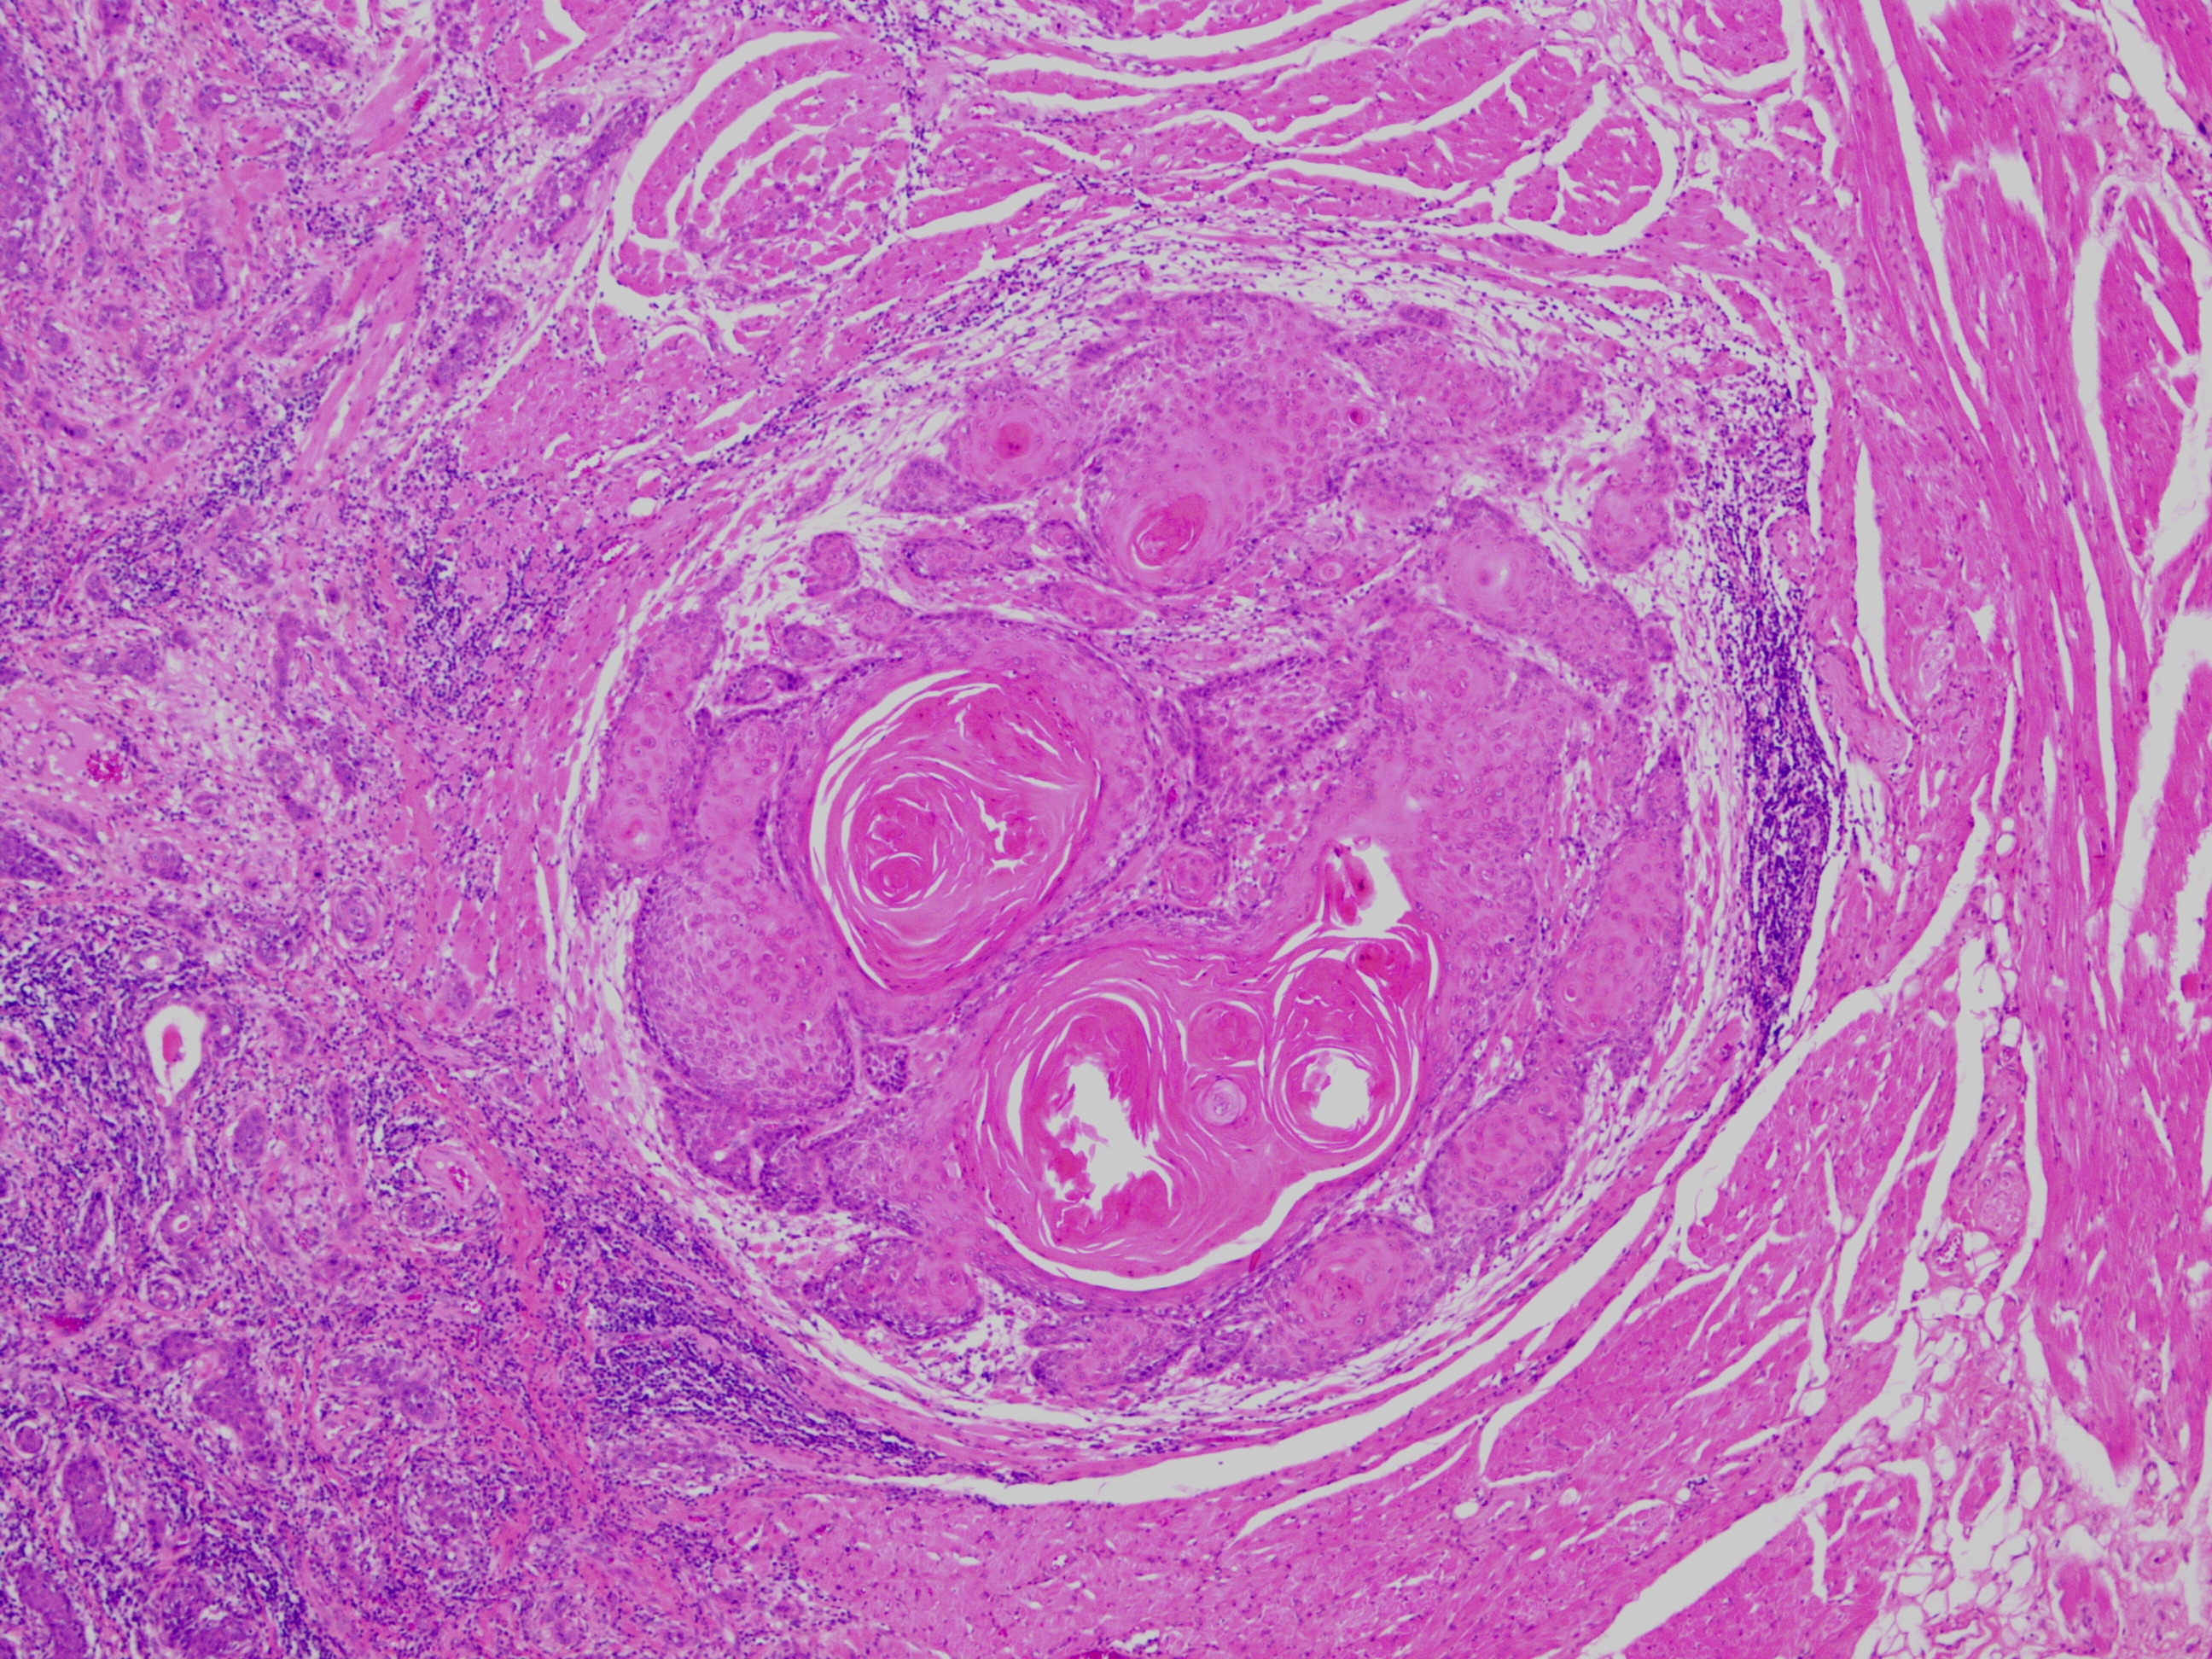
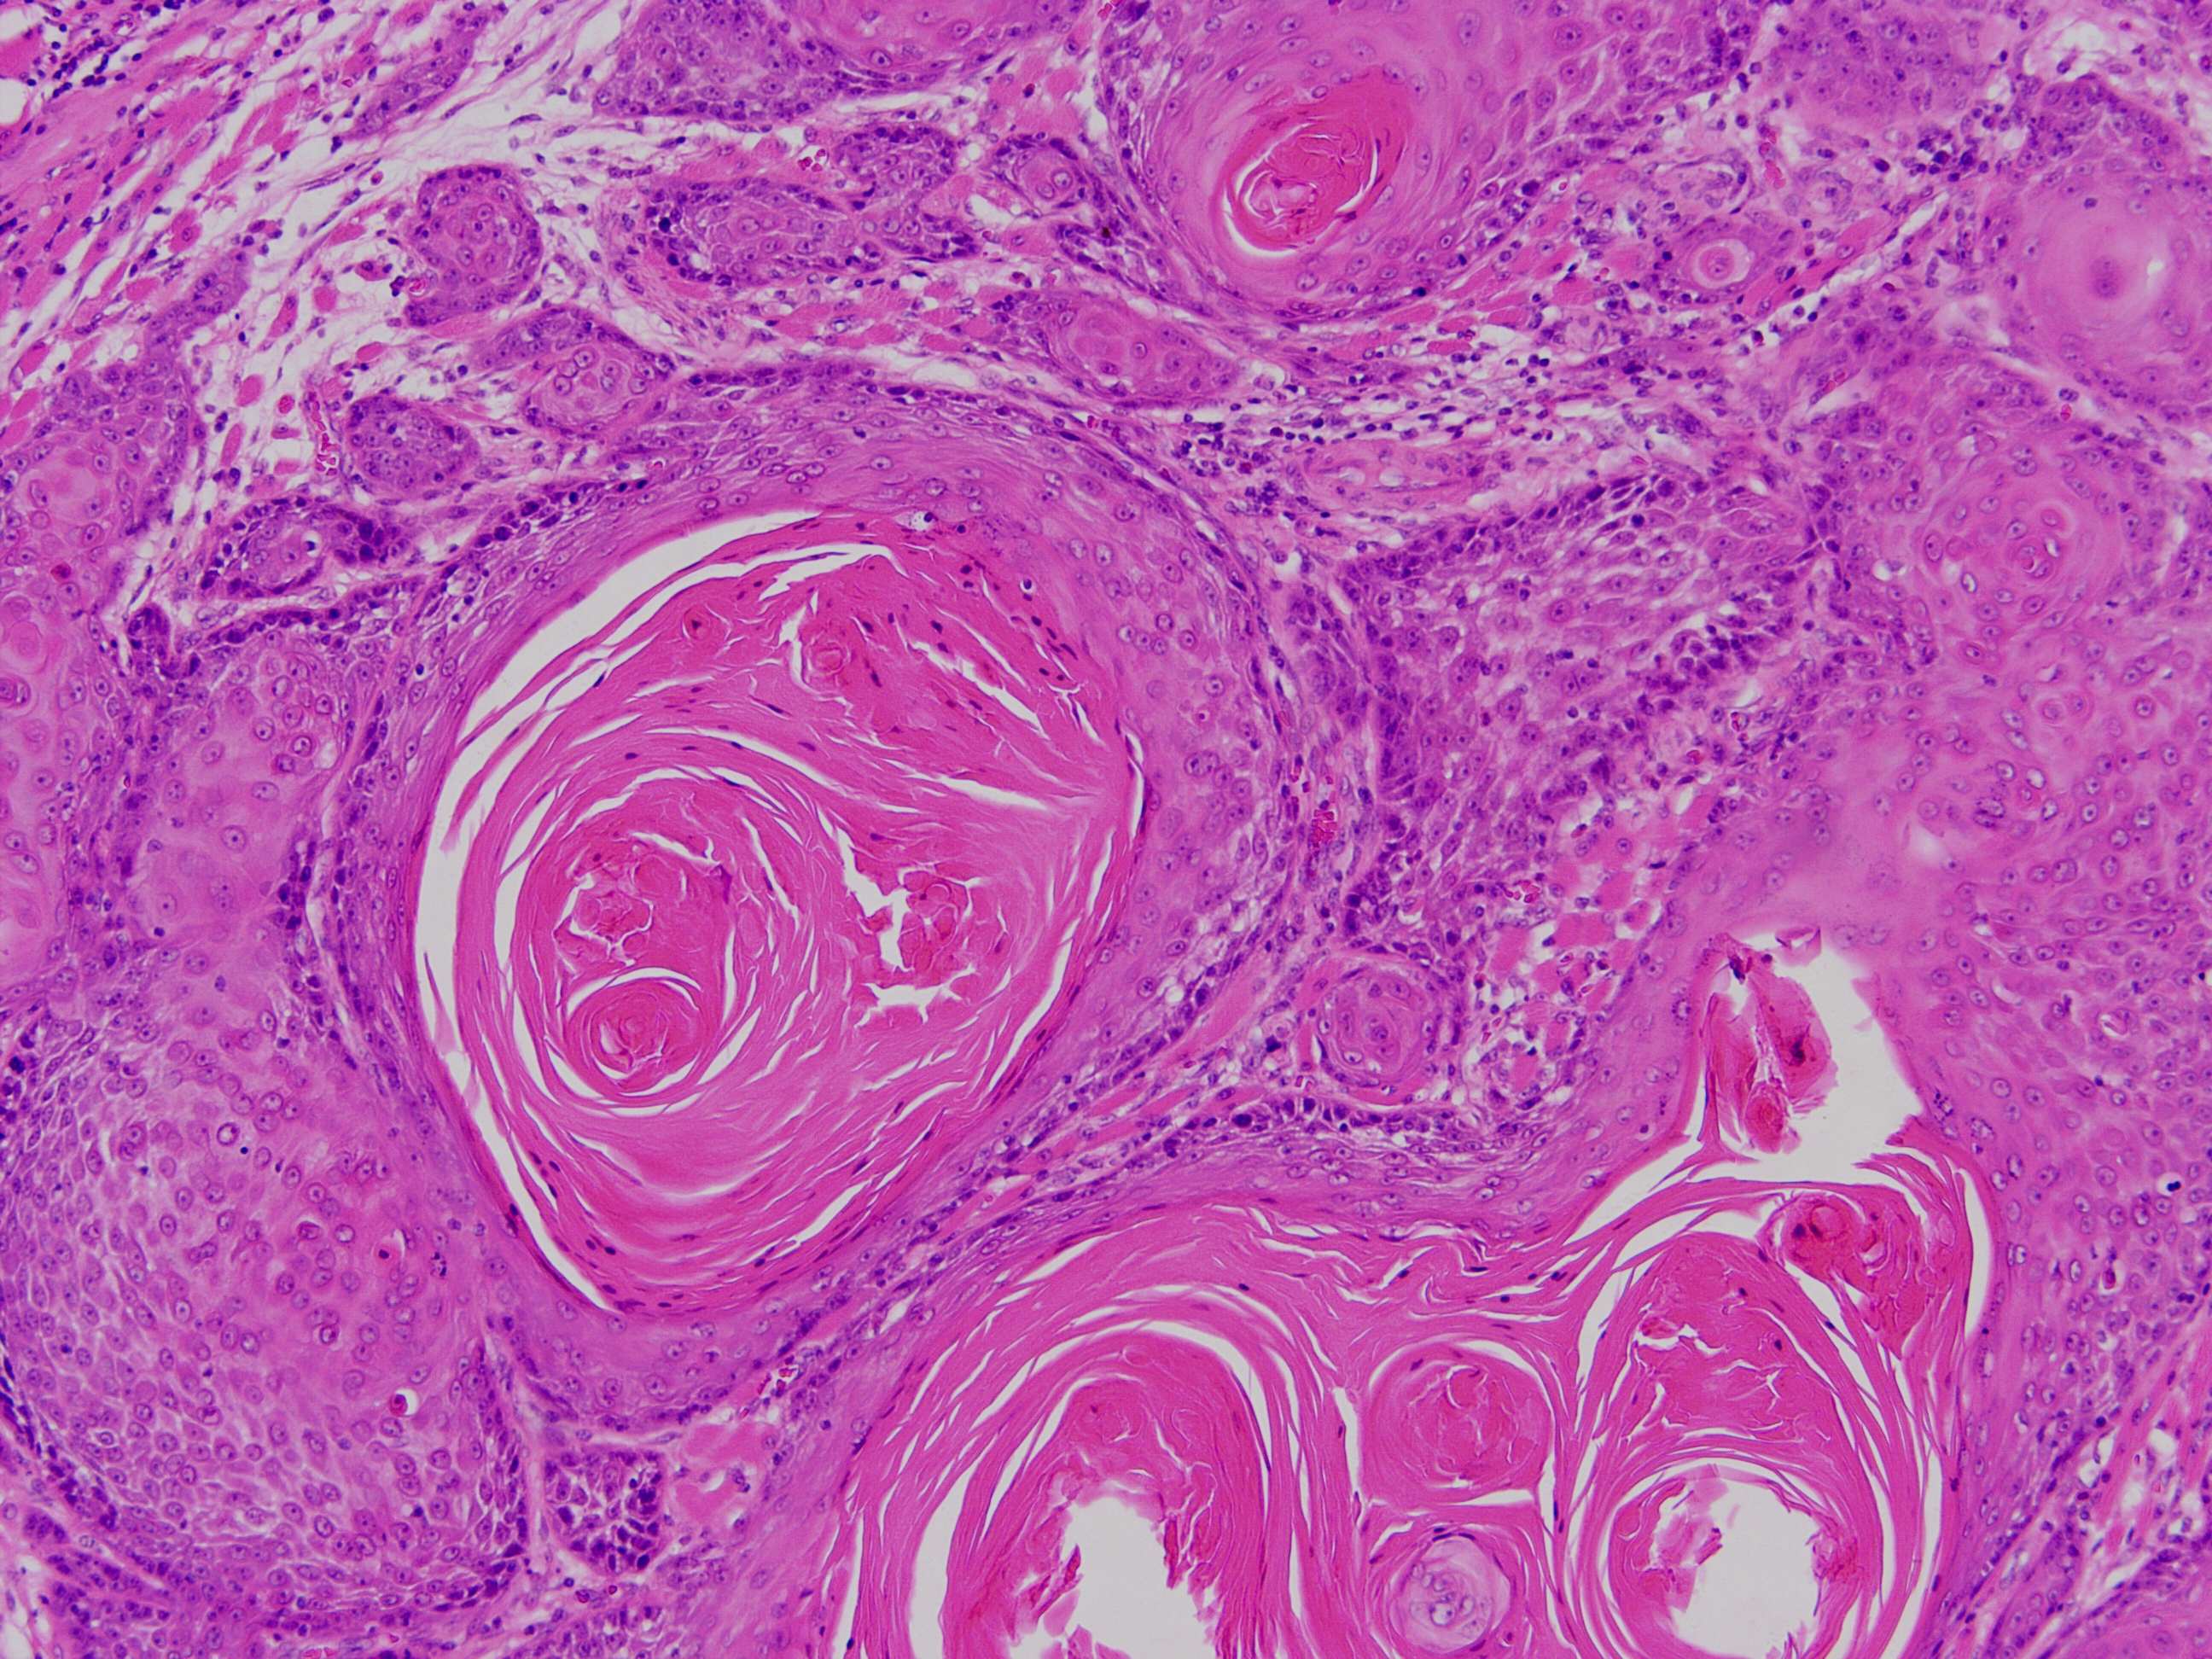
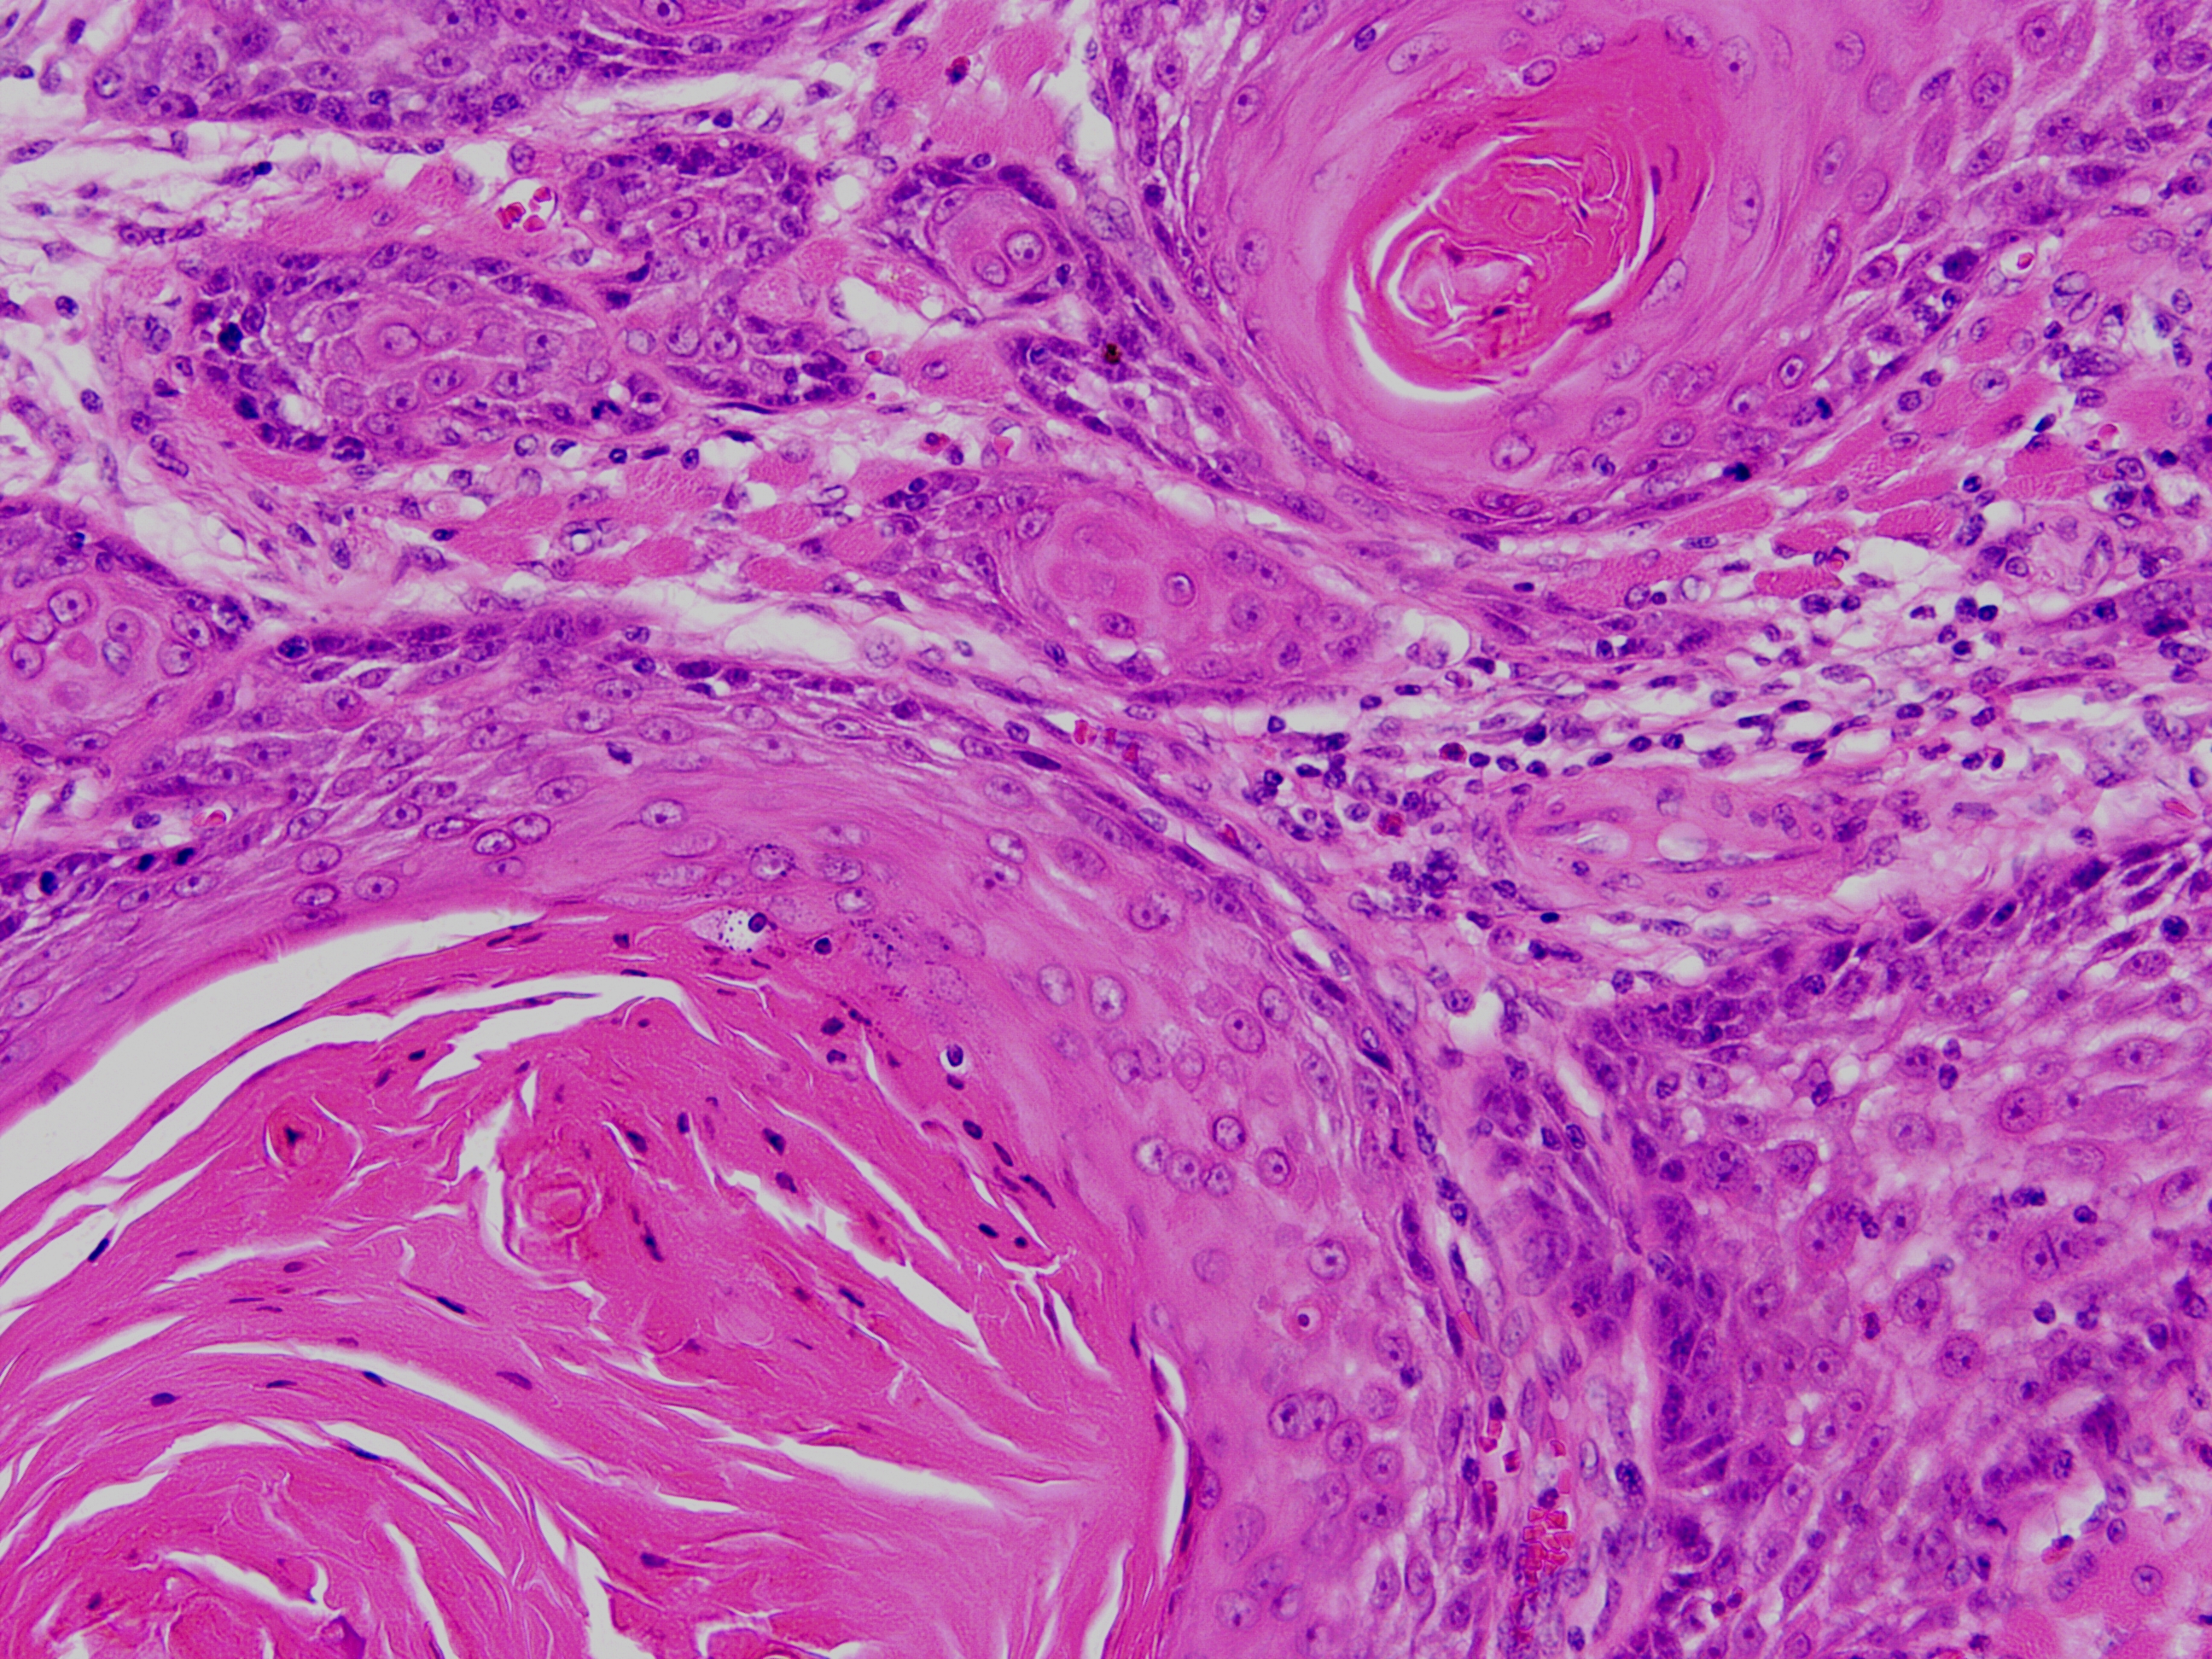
Hematoxylin and eosin section from the tongue, with the central part of the tumor photographed through the microscope using 4x, 10x and 20x objectives, in that order.
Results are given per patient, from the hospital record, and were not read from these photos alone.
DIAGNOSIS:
Well differentiated oral squamous cell carcinoma.
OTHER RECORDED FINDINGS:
The record notes metastasis to head and neck lymph nodes. No evidence of perineural invasion or vascular invasion is recorded. The record gives the surgical margin as clear of tumor.